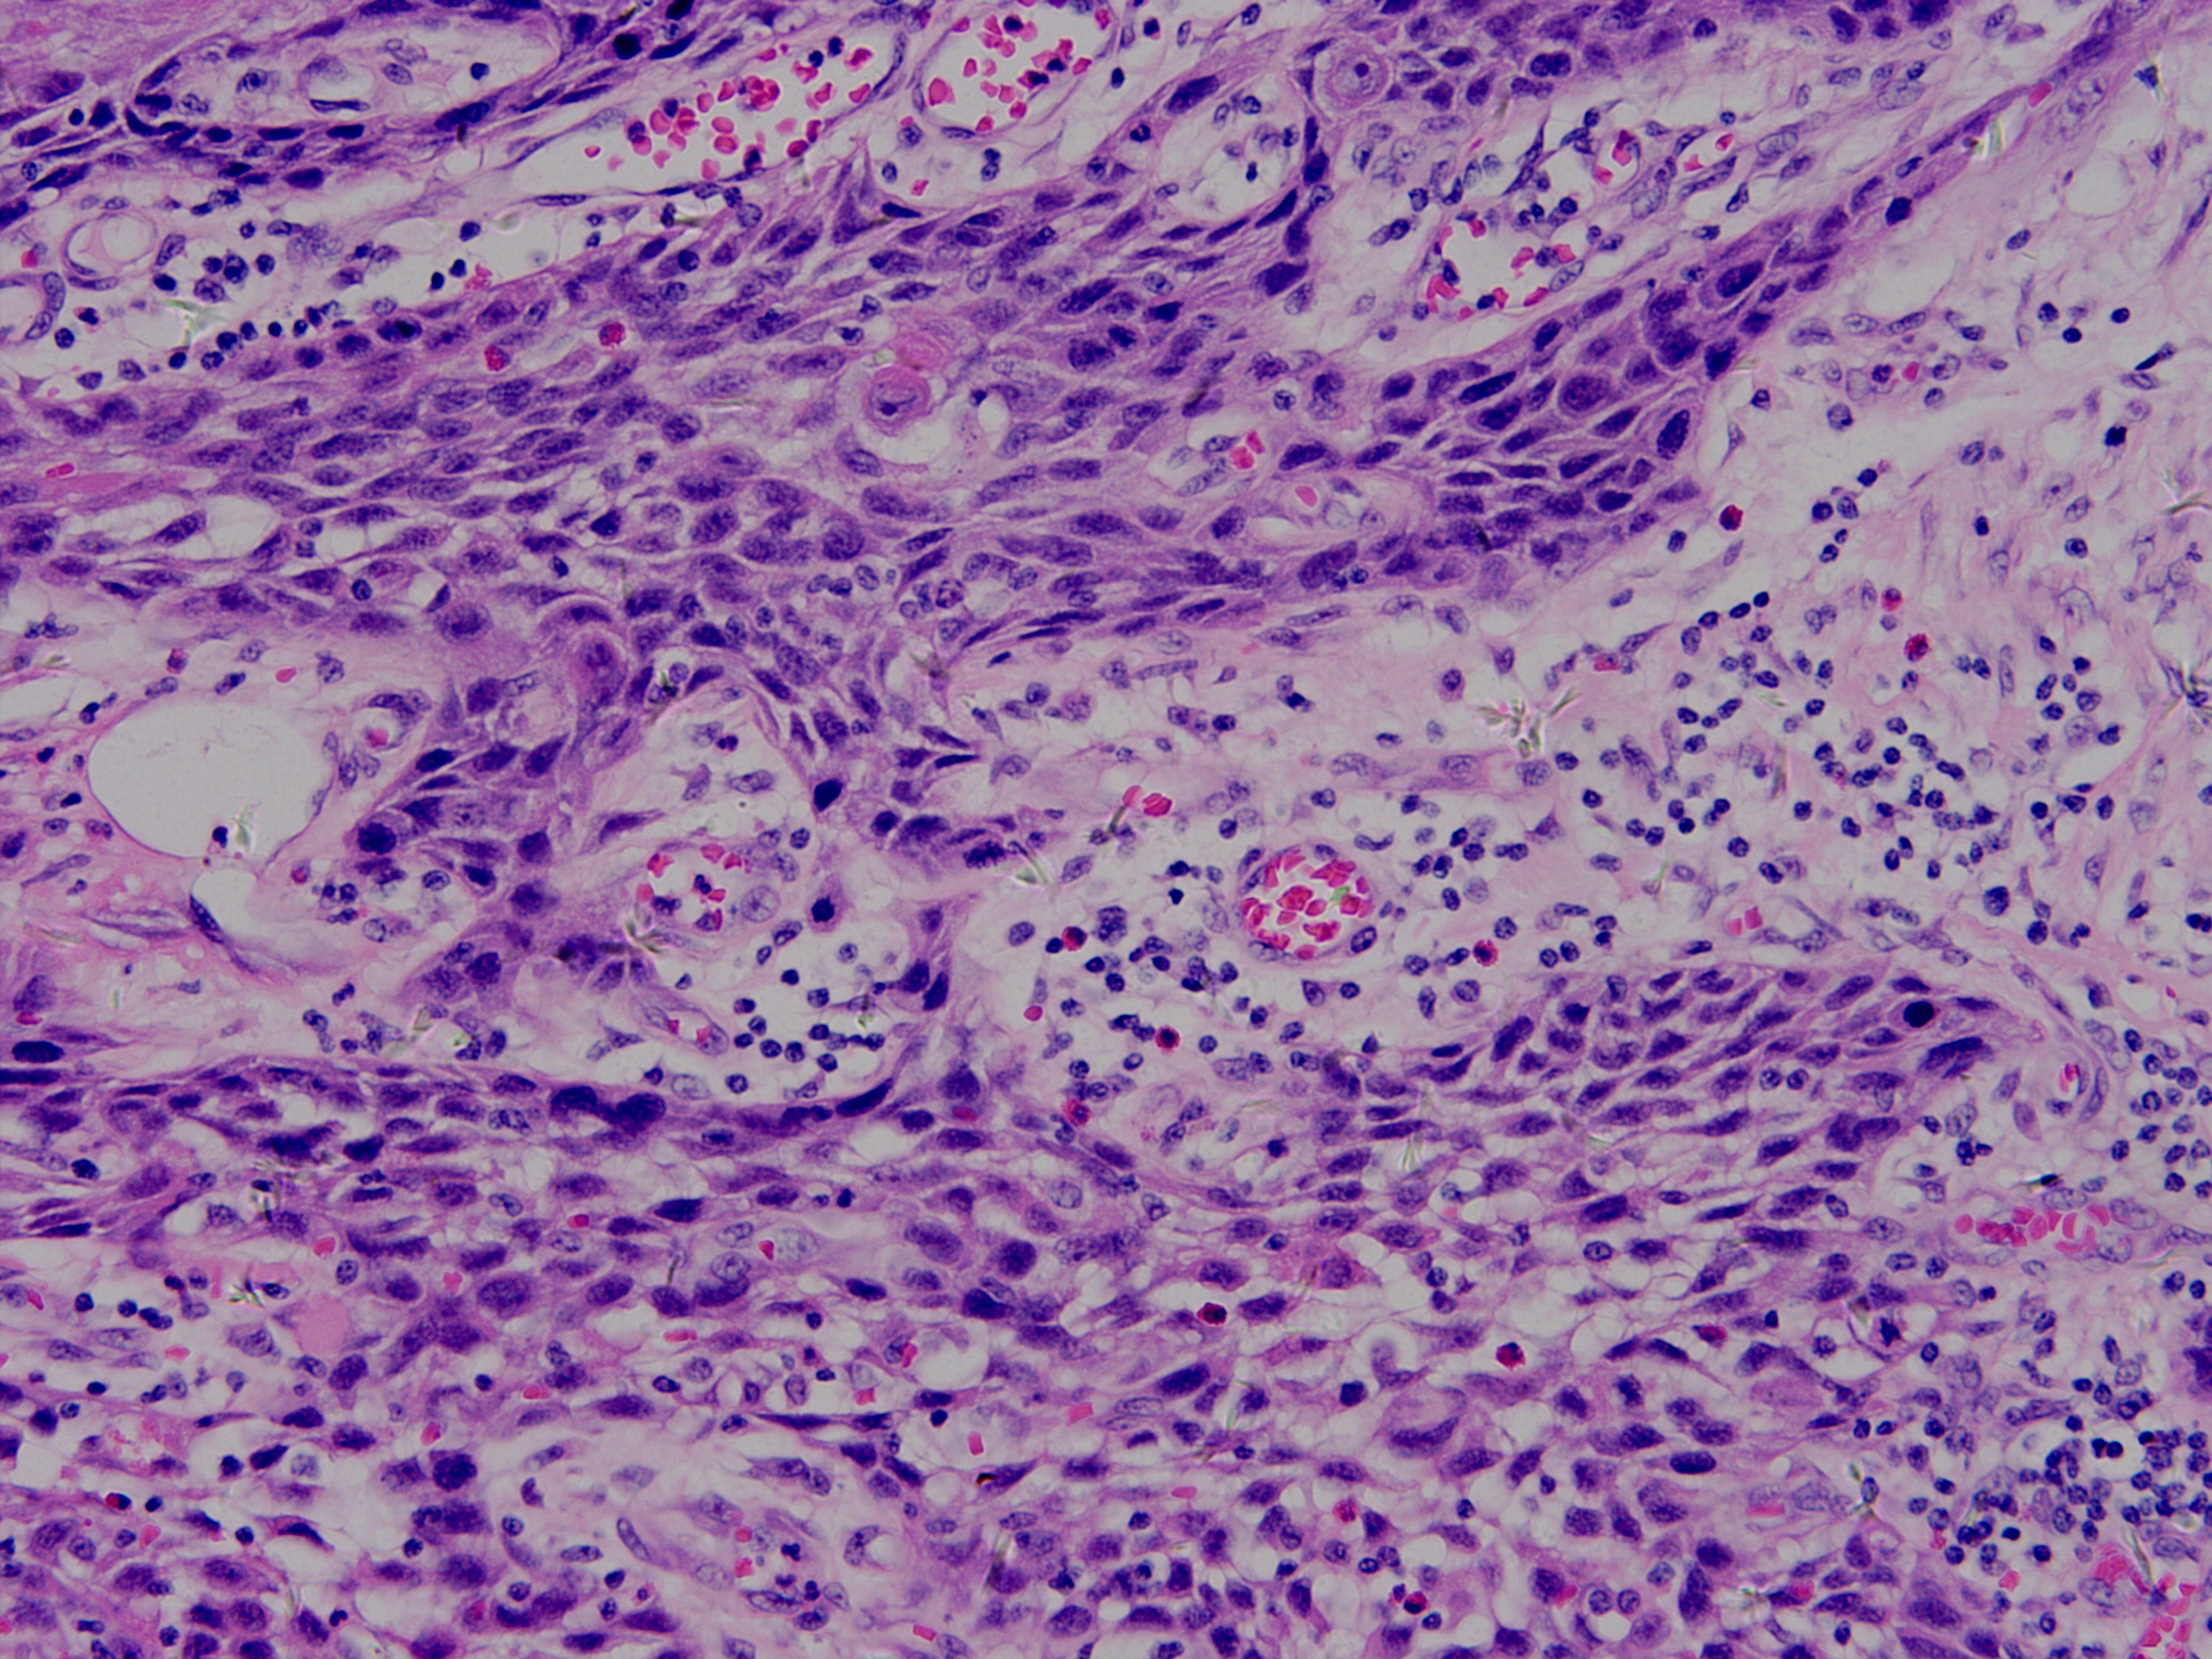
(H&E, original magnification x200)
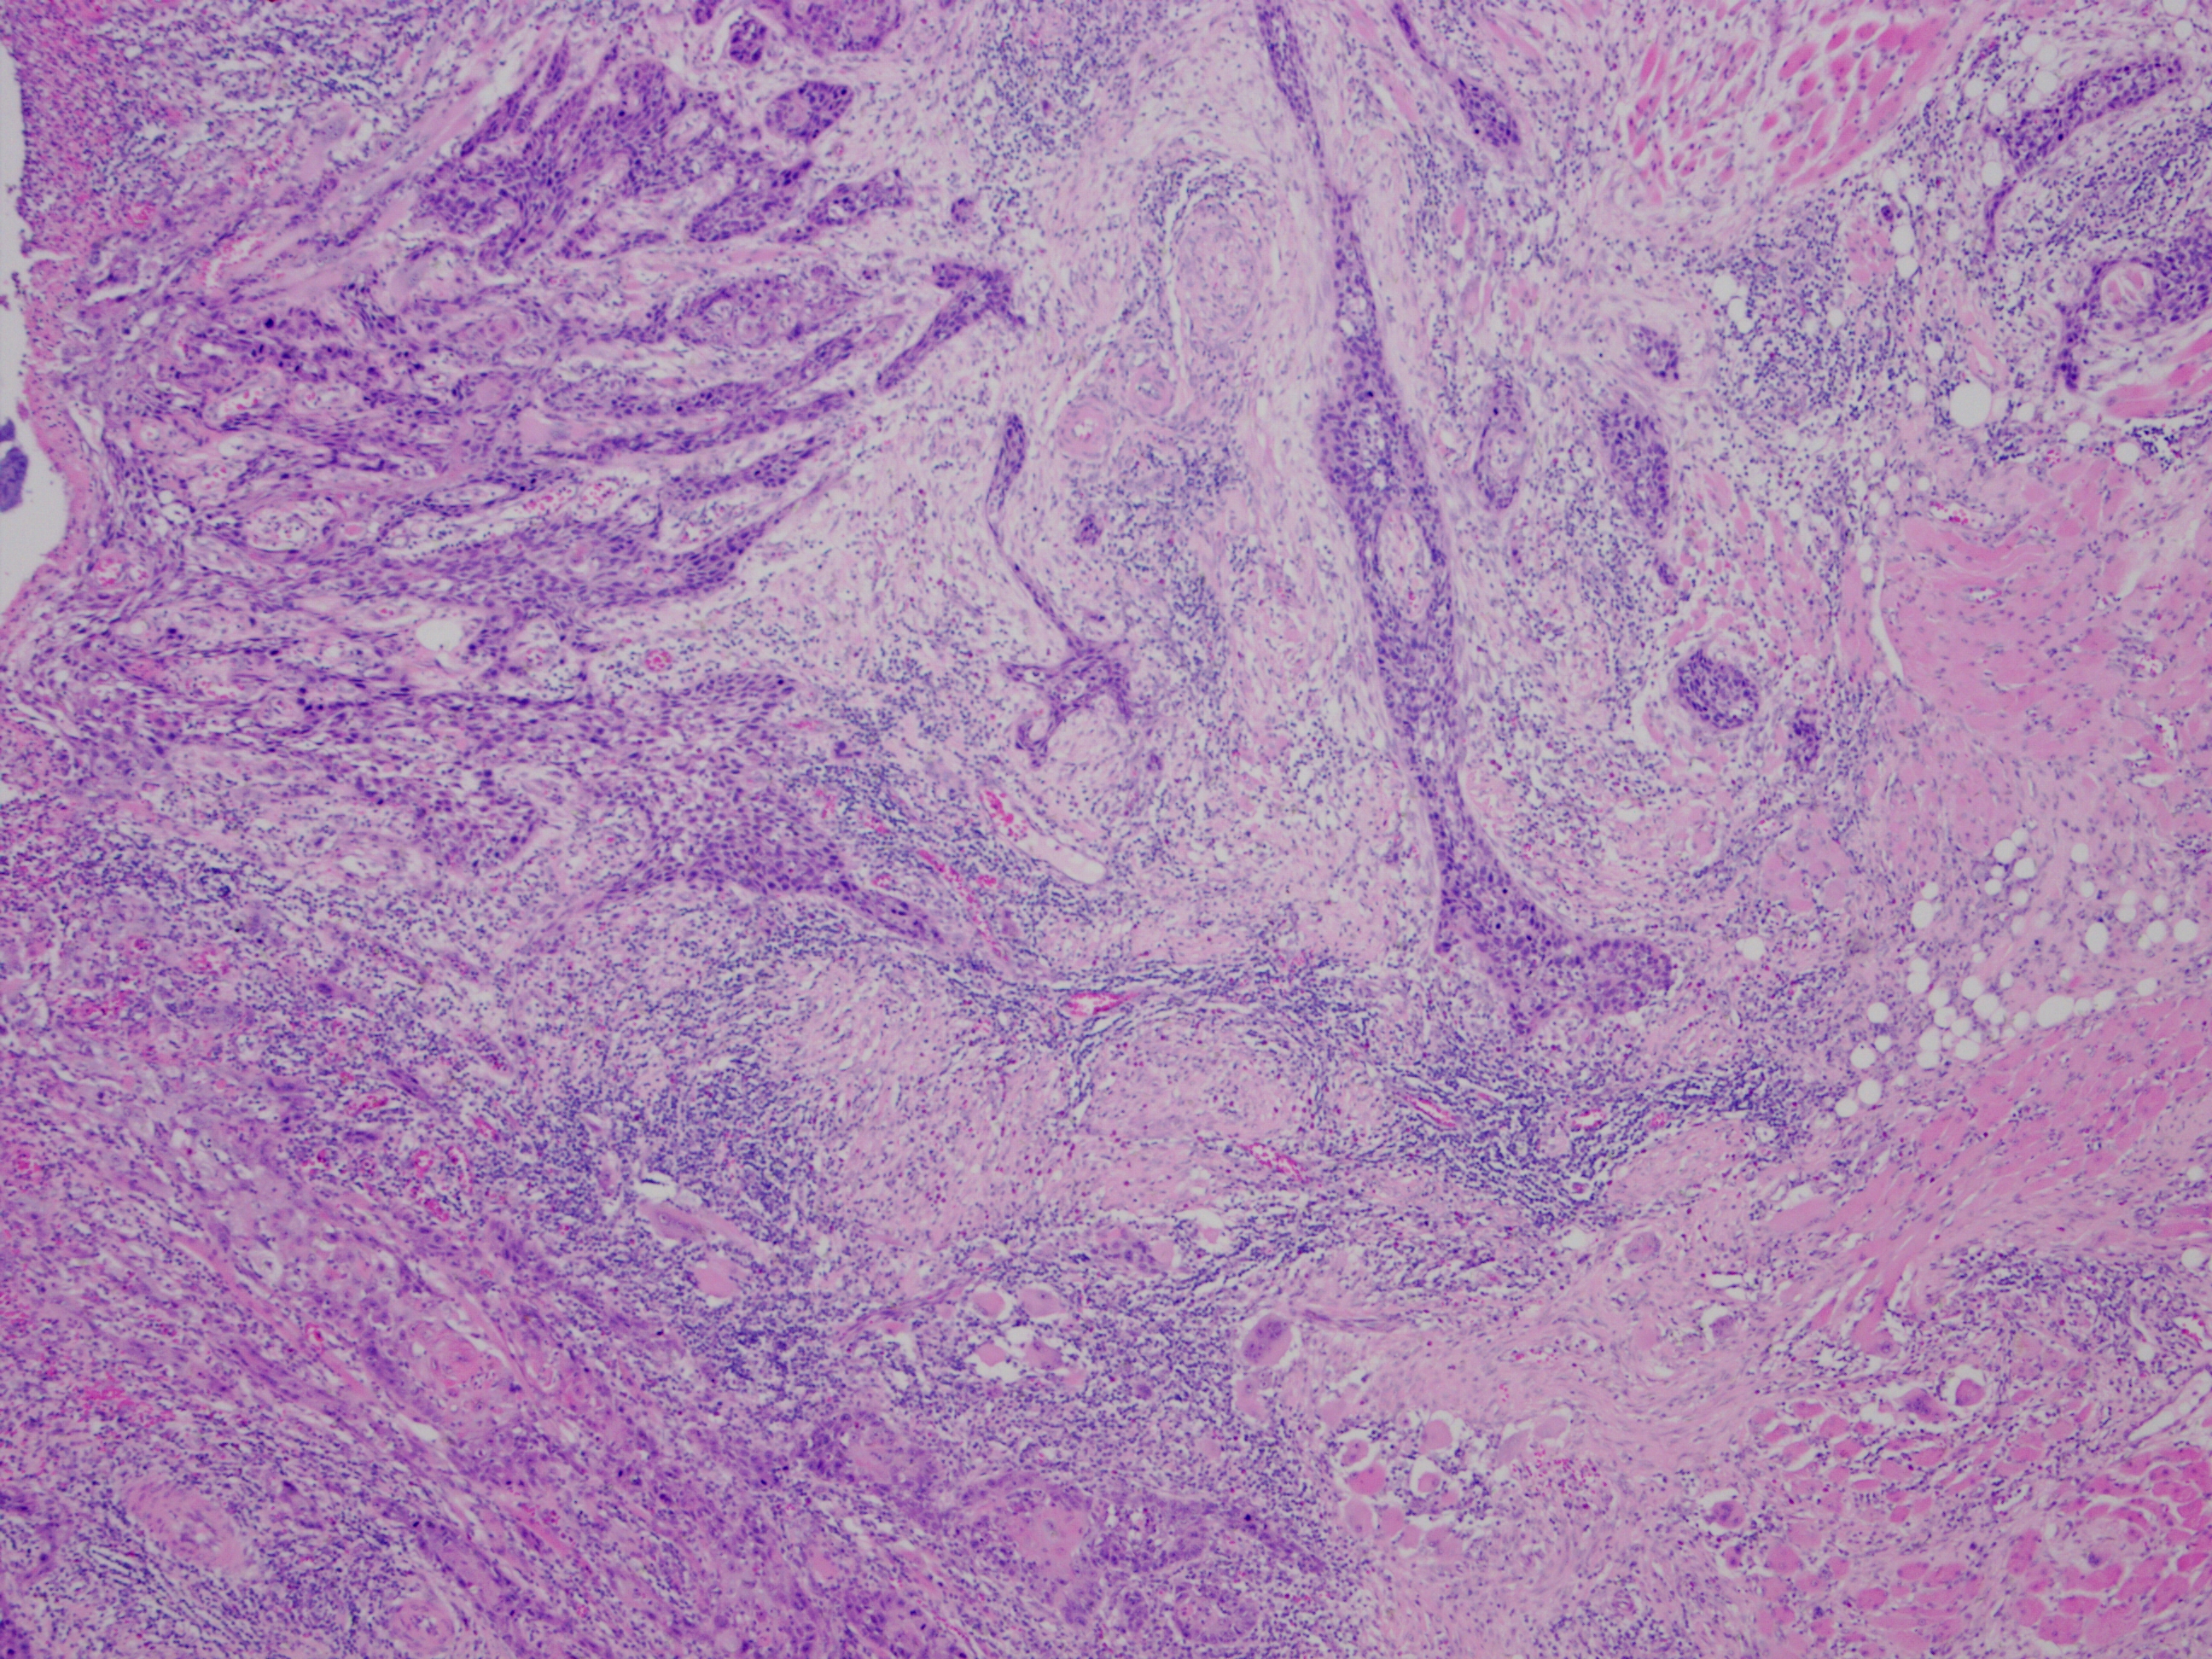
(H&E, original magnification x40)
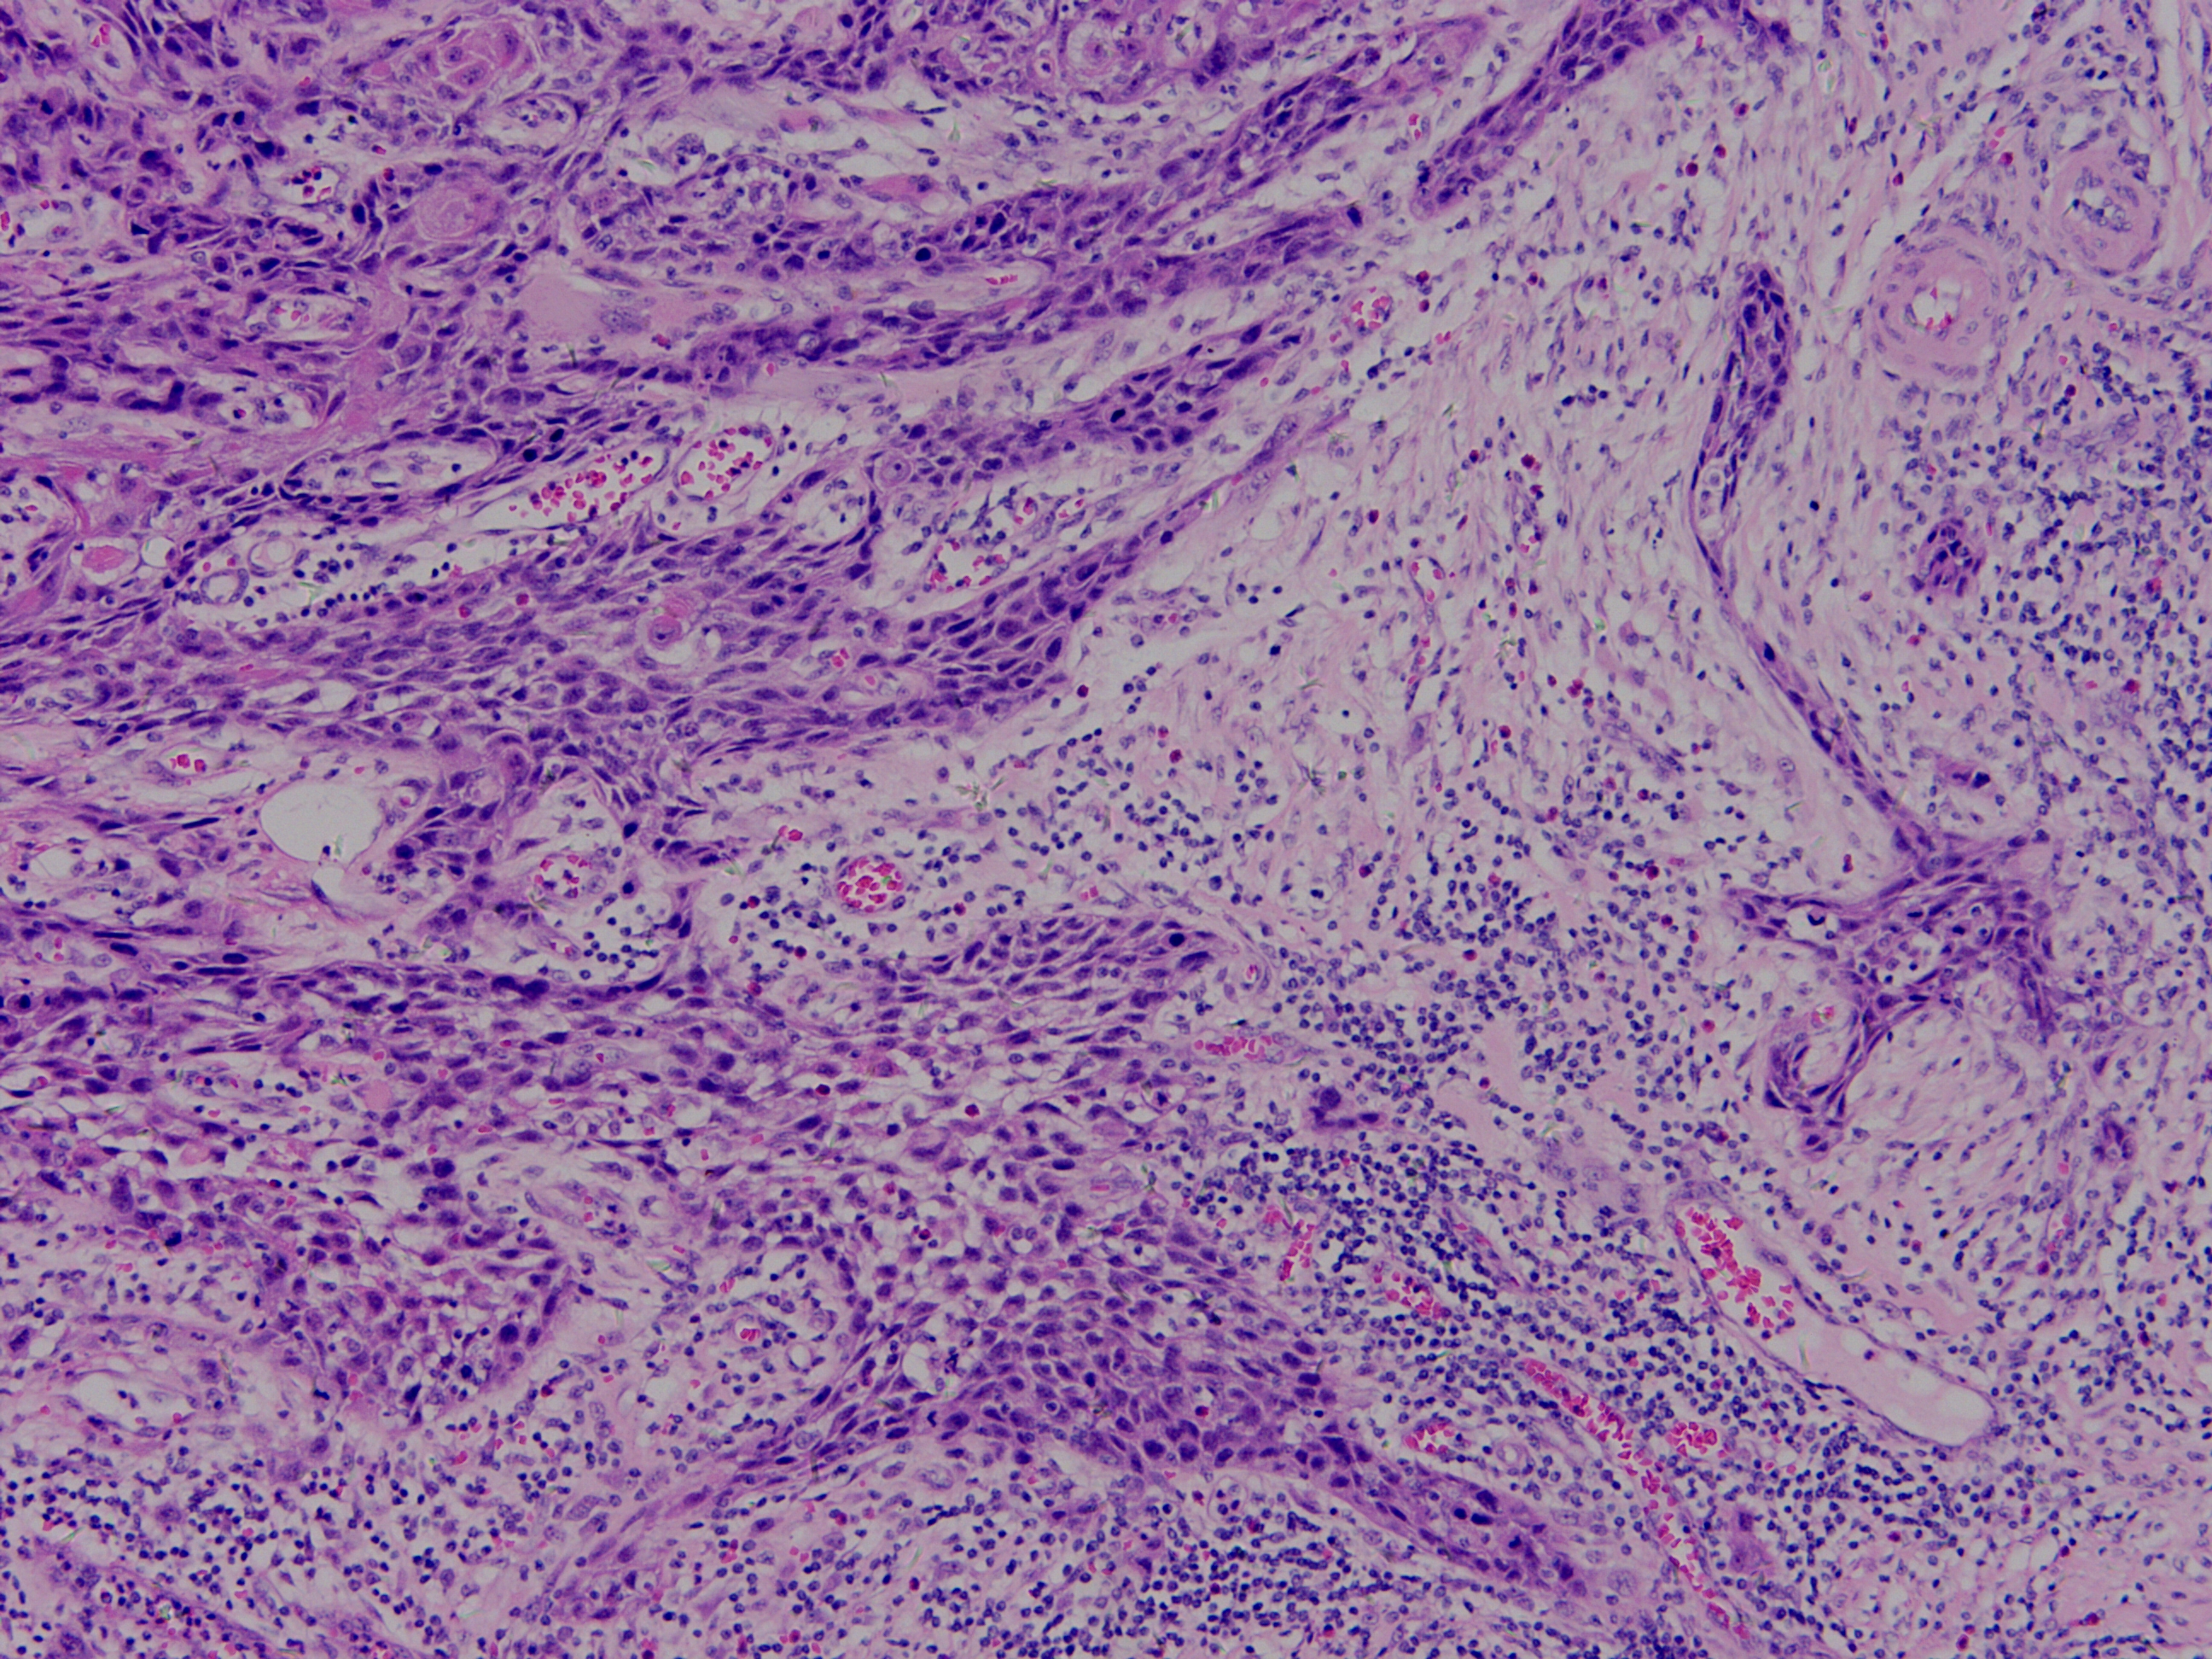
(H&E, original magnification x100)
Formalin-fixed, paraffin-embedded tissue from the tongue, stained with H&E; three views of one area from the center of the lesion.
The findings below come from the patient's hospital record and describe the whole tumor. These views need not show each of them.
Diagnosis: oral squamous cell carcinoma
Histologic grade: moderately differentiated
Vascular invasion: not recorded
Perineural invasion: not recorded
Regional lymph node metastasis: not recorded
Surgical margin: clear of tumor